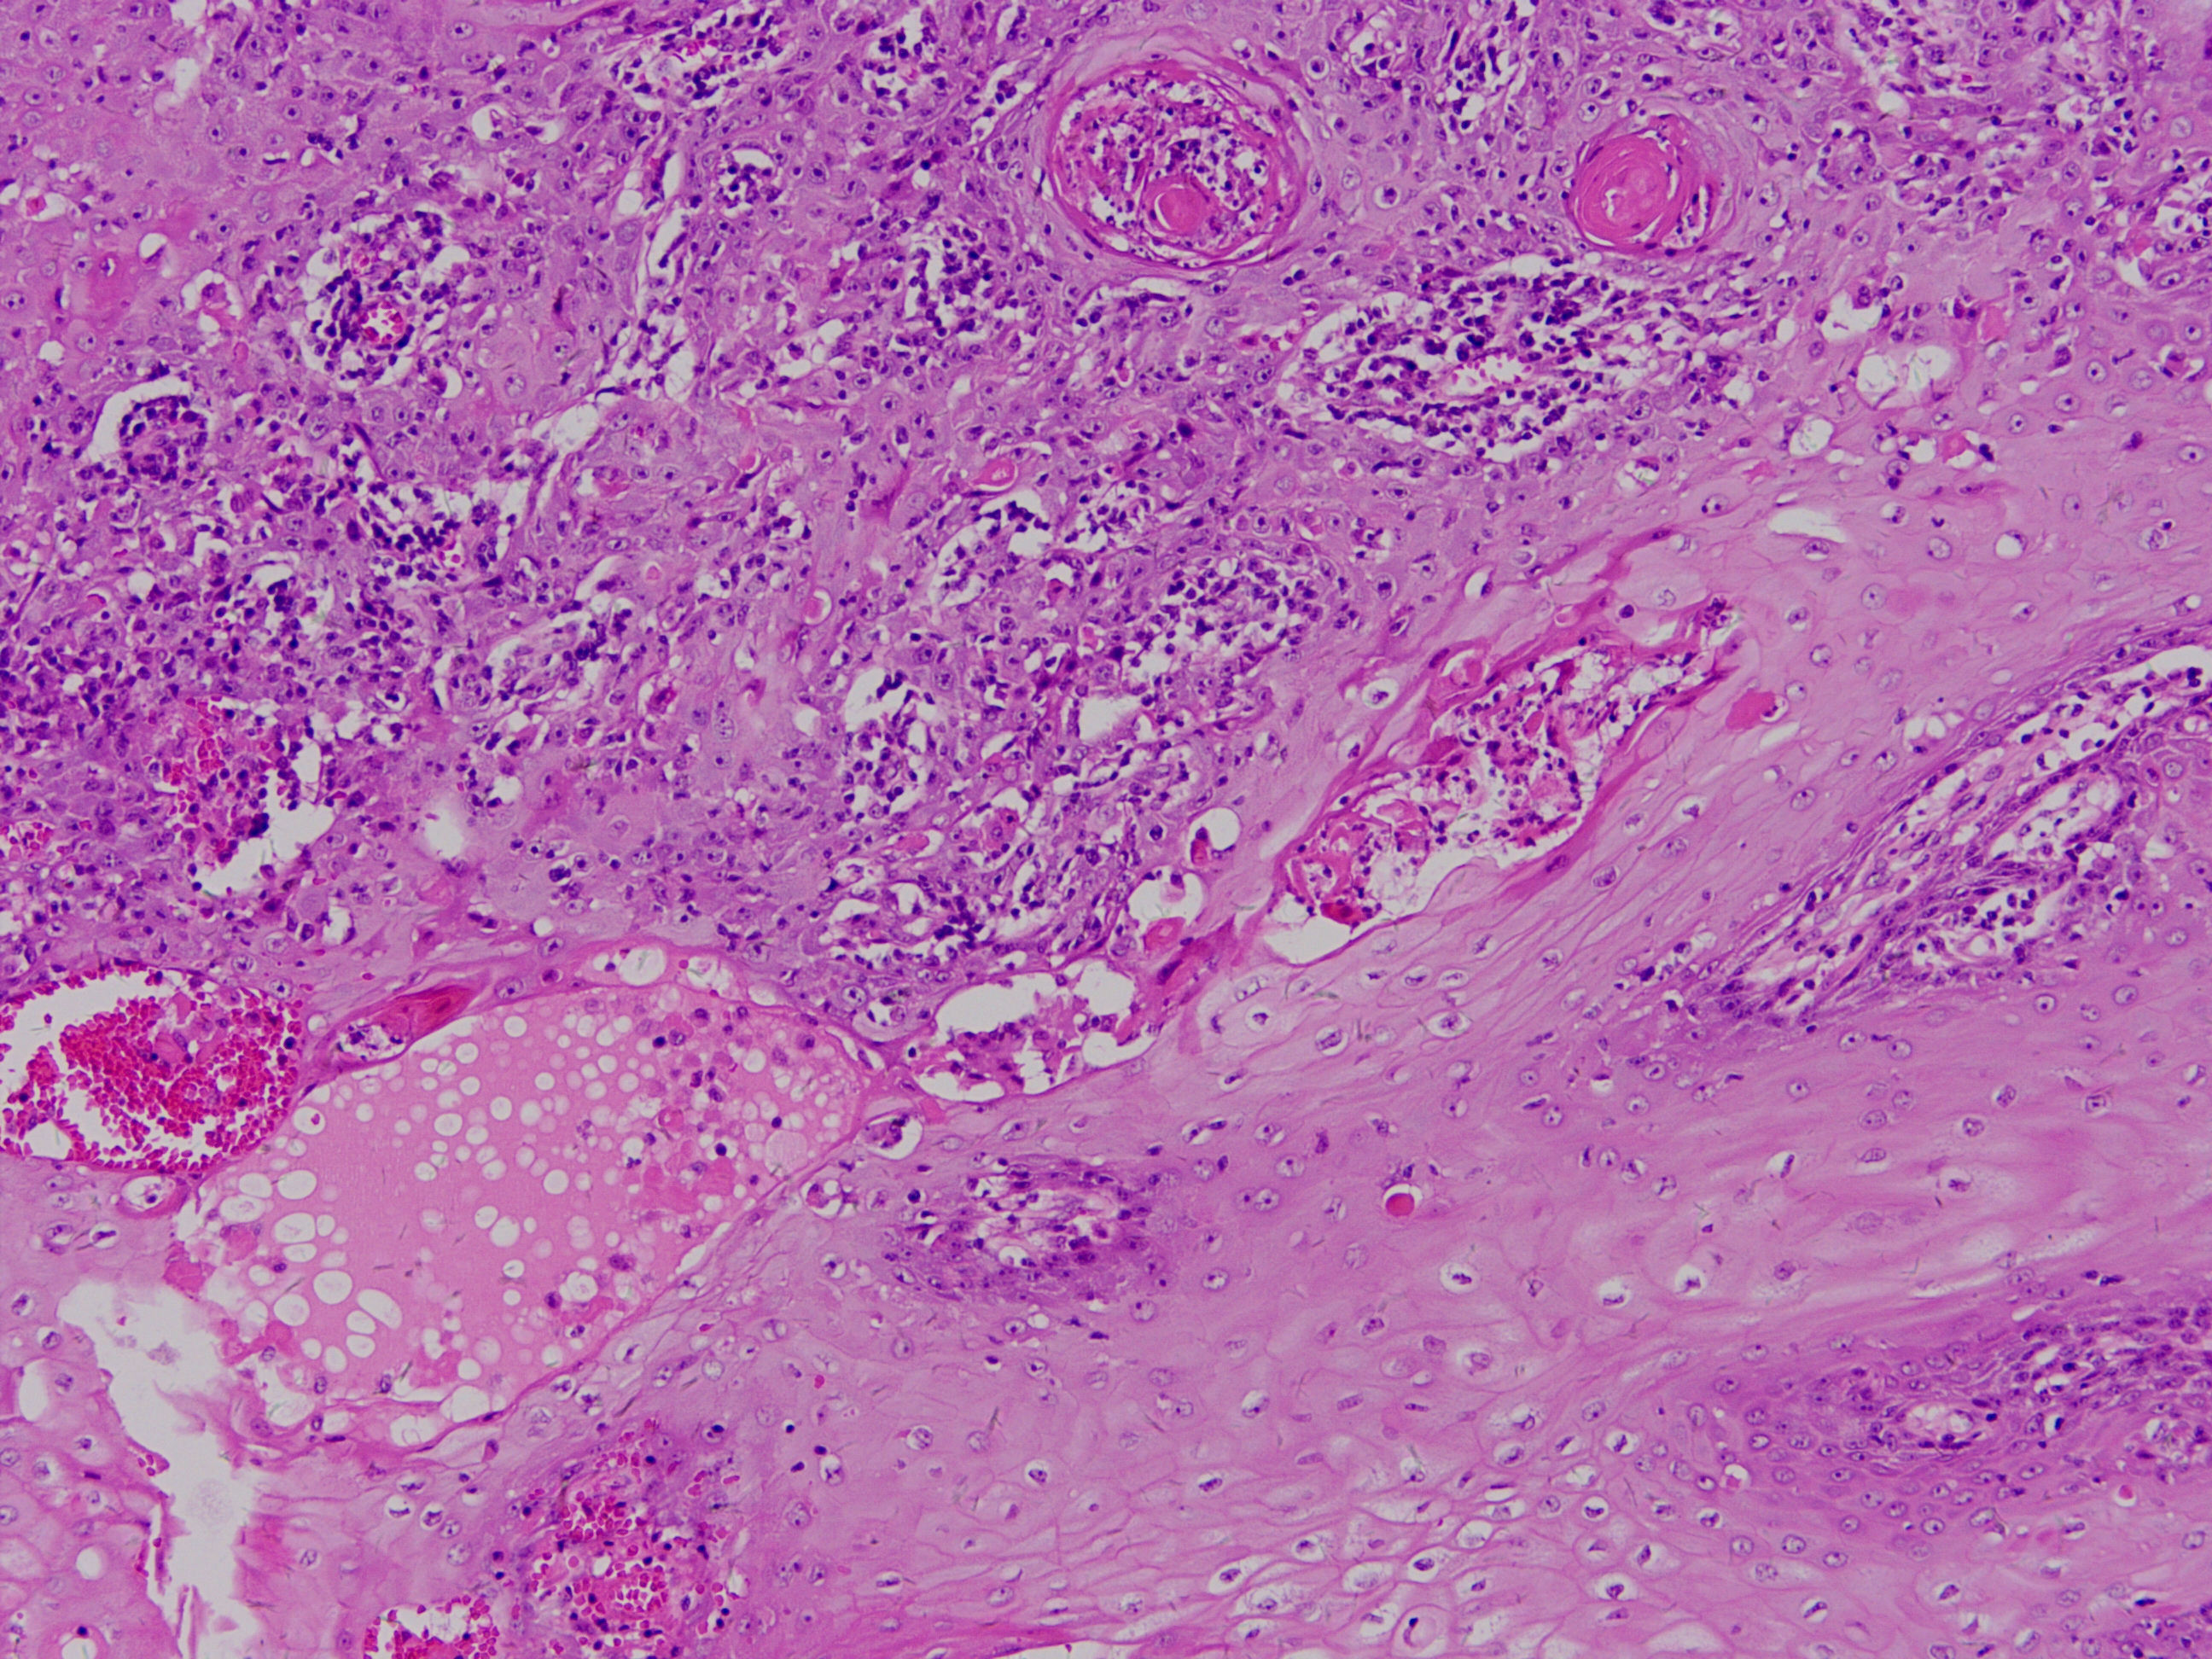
Figure 1. H&E, original magnification x100.
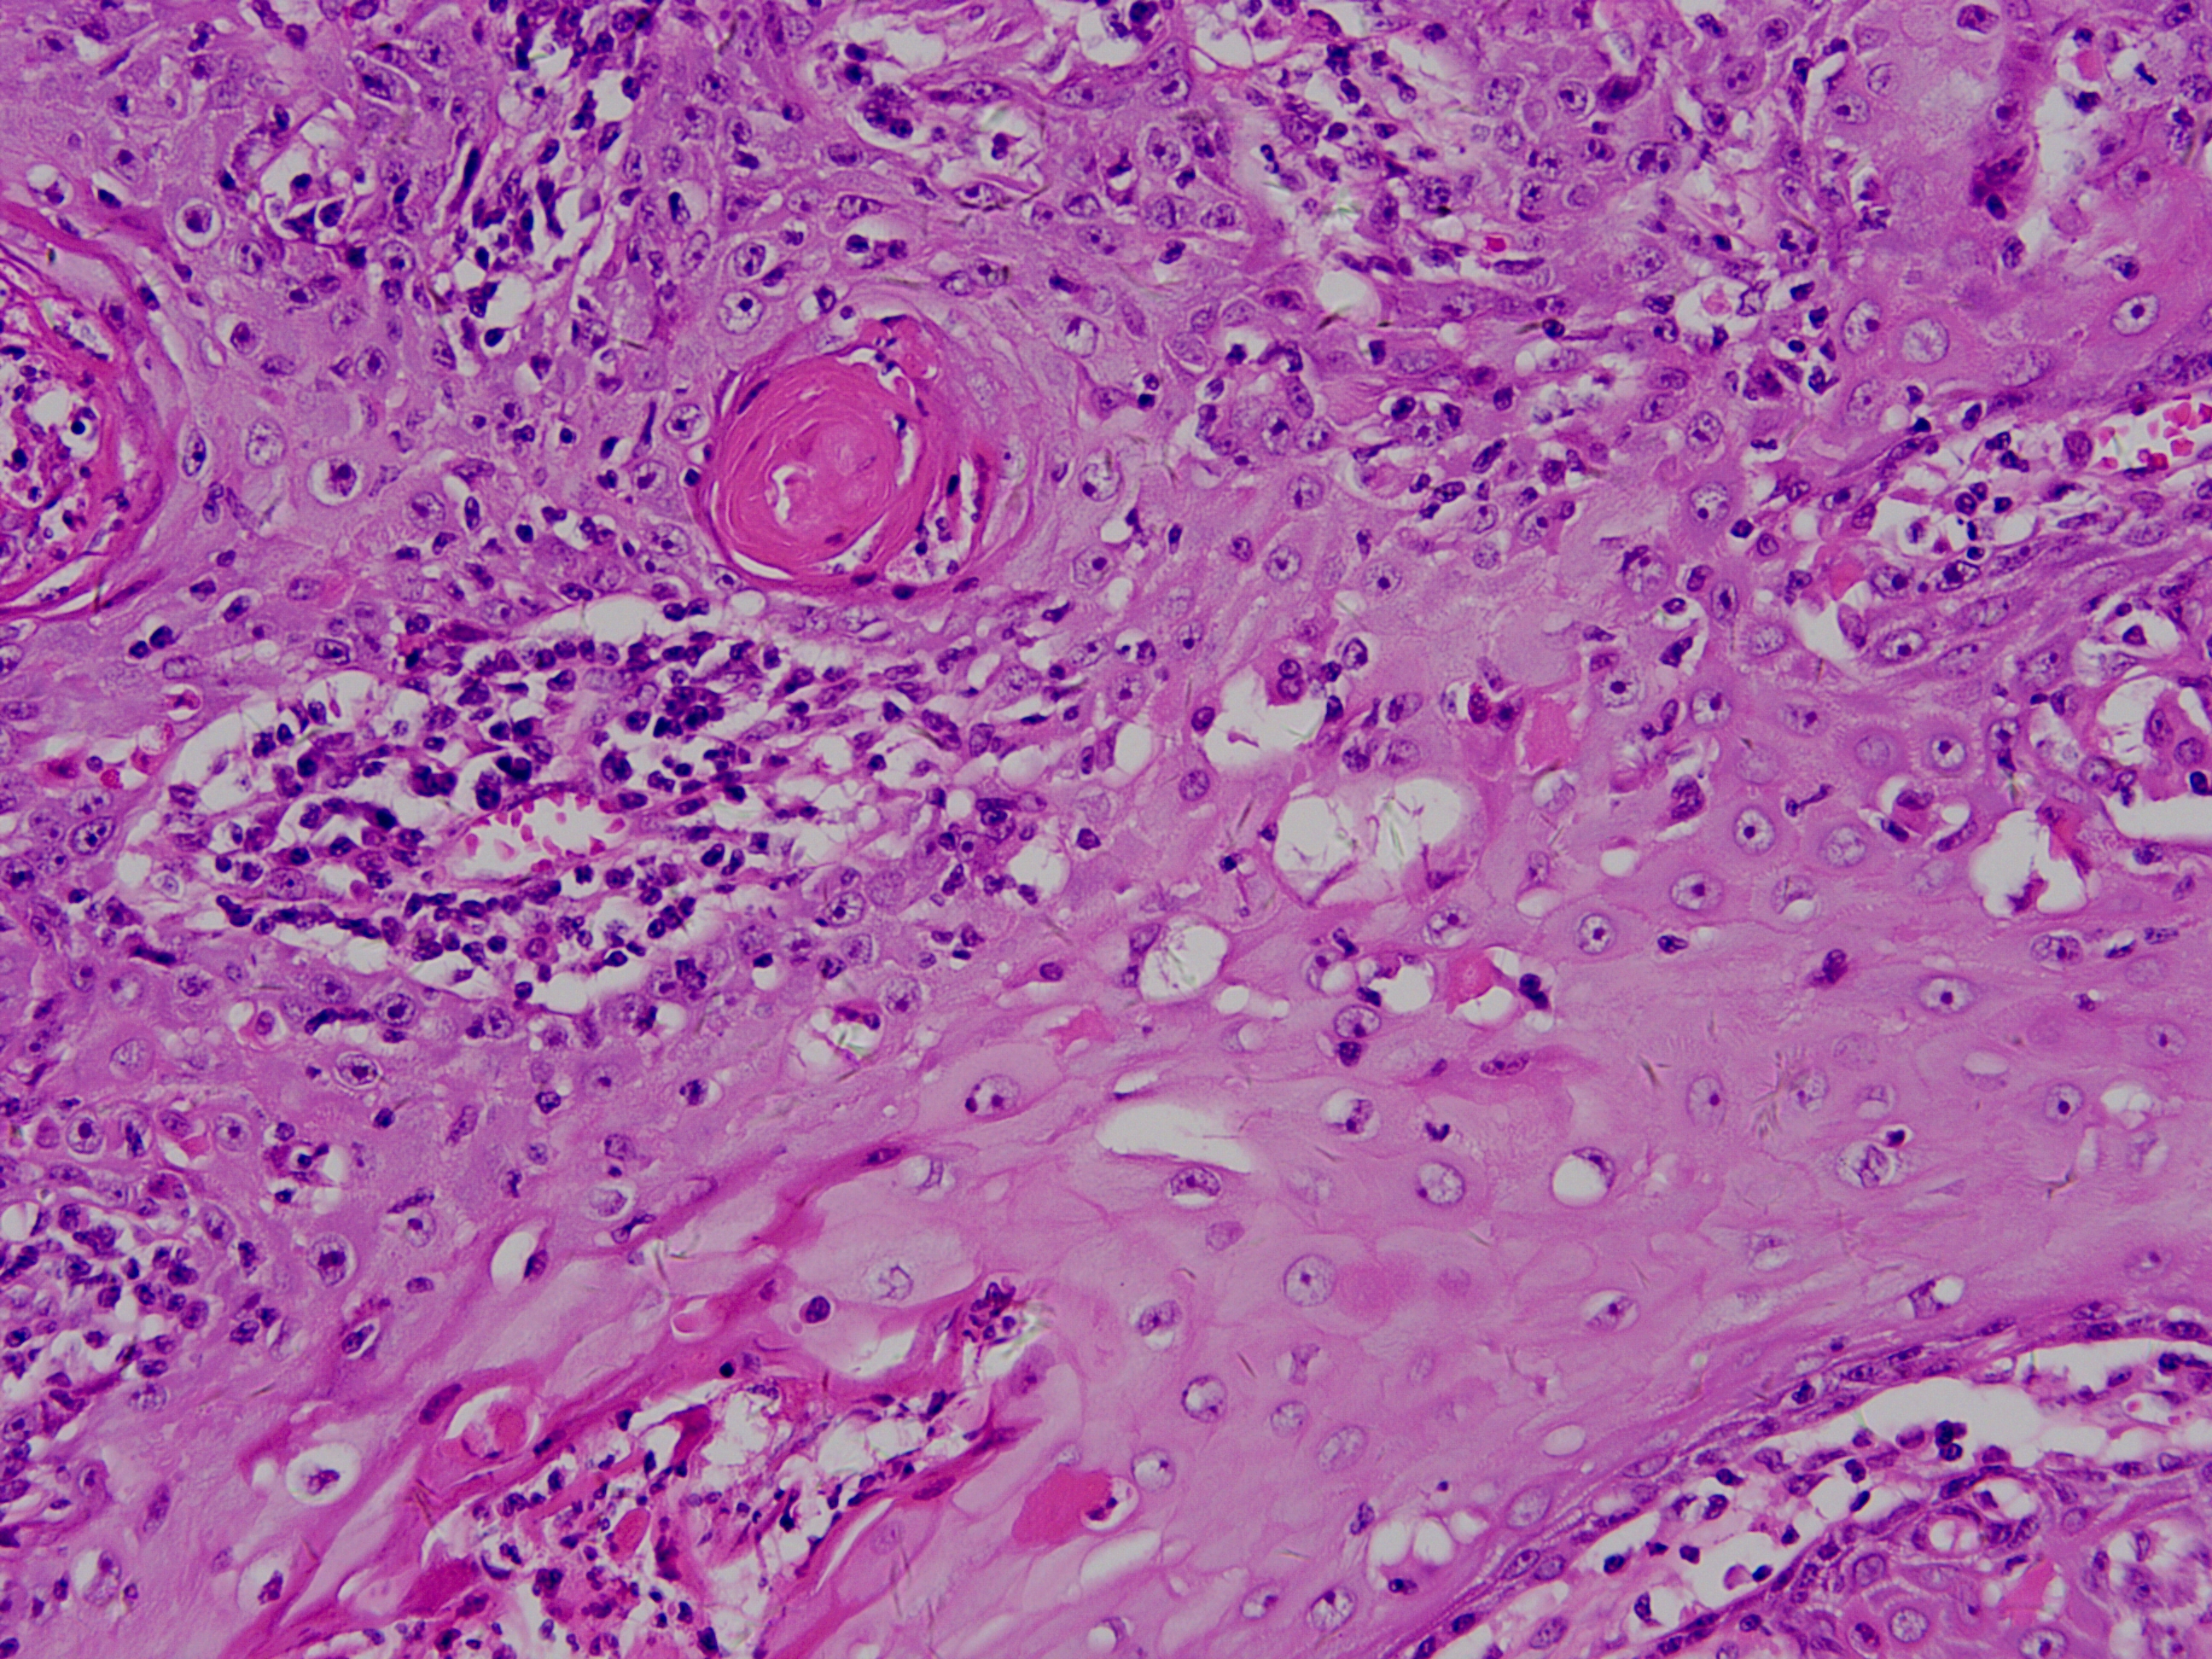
Figure 2. H&E, original magnification x200.
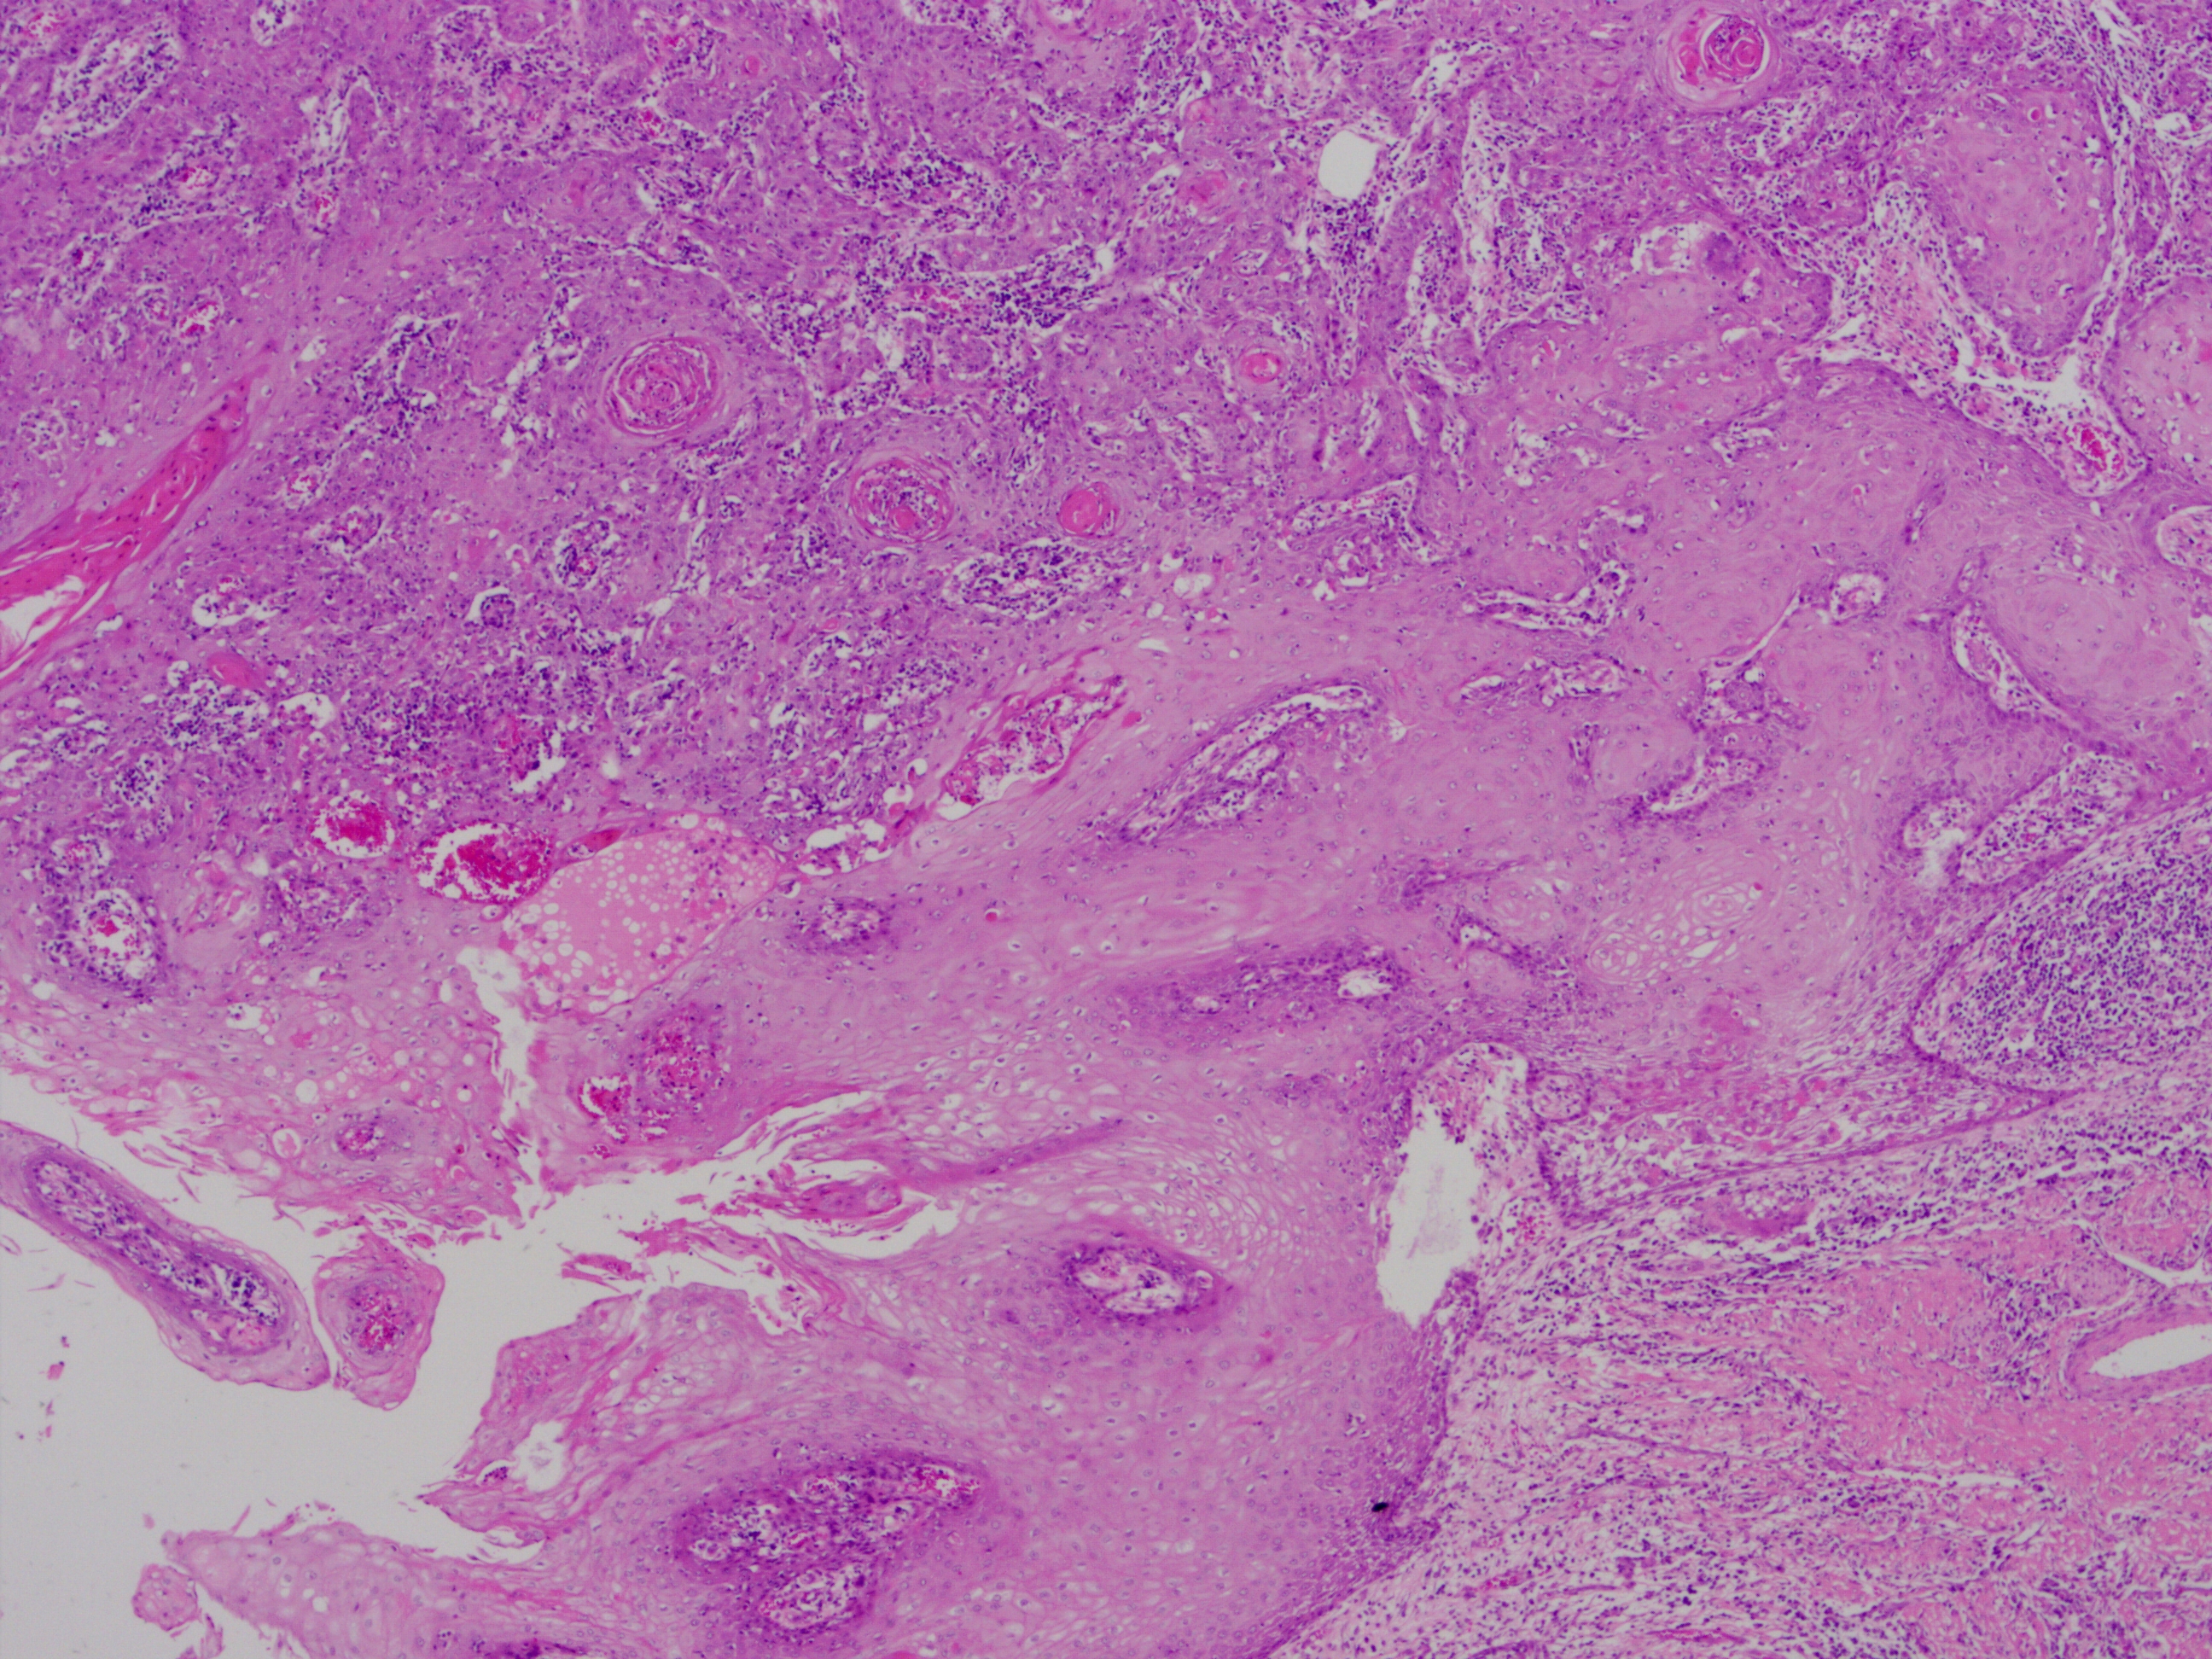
Figure 3. H&E, original magnification x40.
Paraffin section from the gingiva or jaw, H&E: three microscope photos from the tumor.
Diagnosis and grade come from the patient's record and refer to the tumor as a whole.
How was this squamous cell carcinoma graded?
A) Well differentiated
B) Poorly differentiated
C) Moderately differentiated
Answer: C) Moderately differentiated.